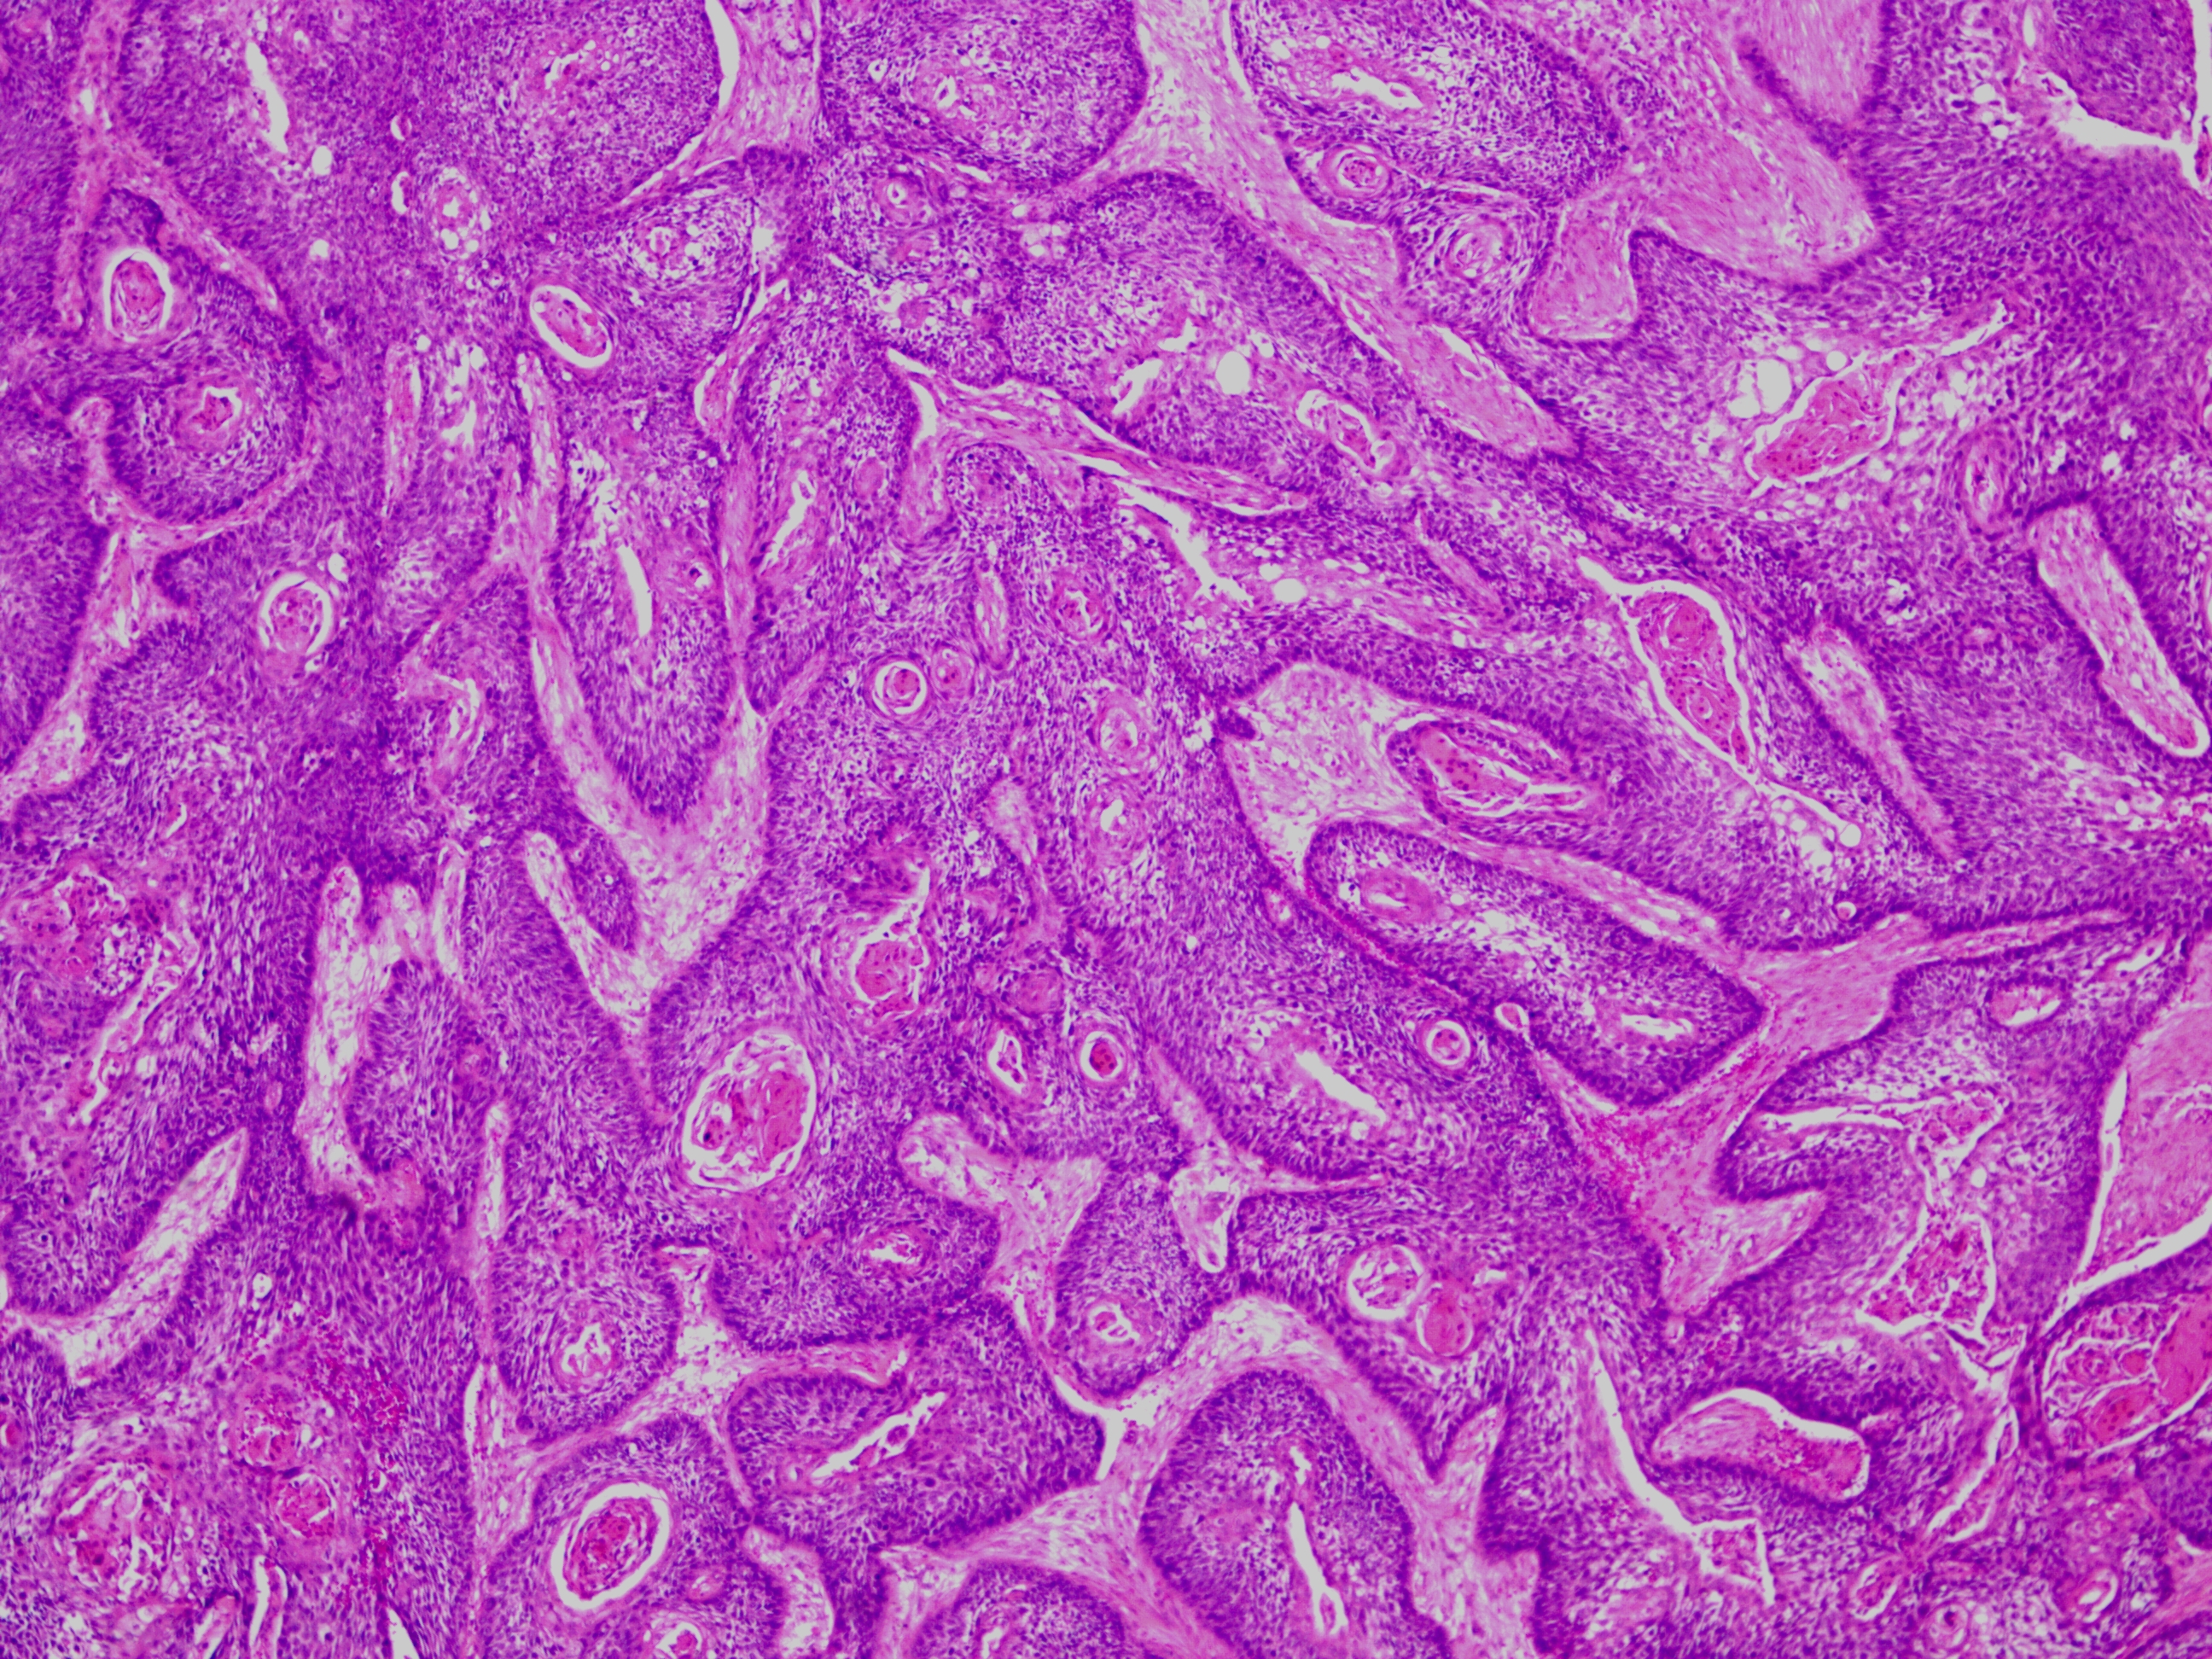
Above: 4x objective.
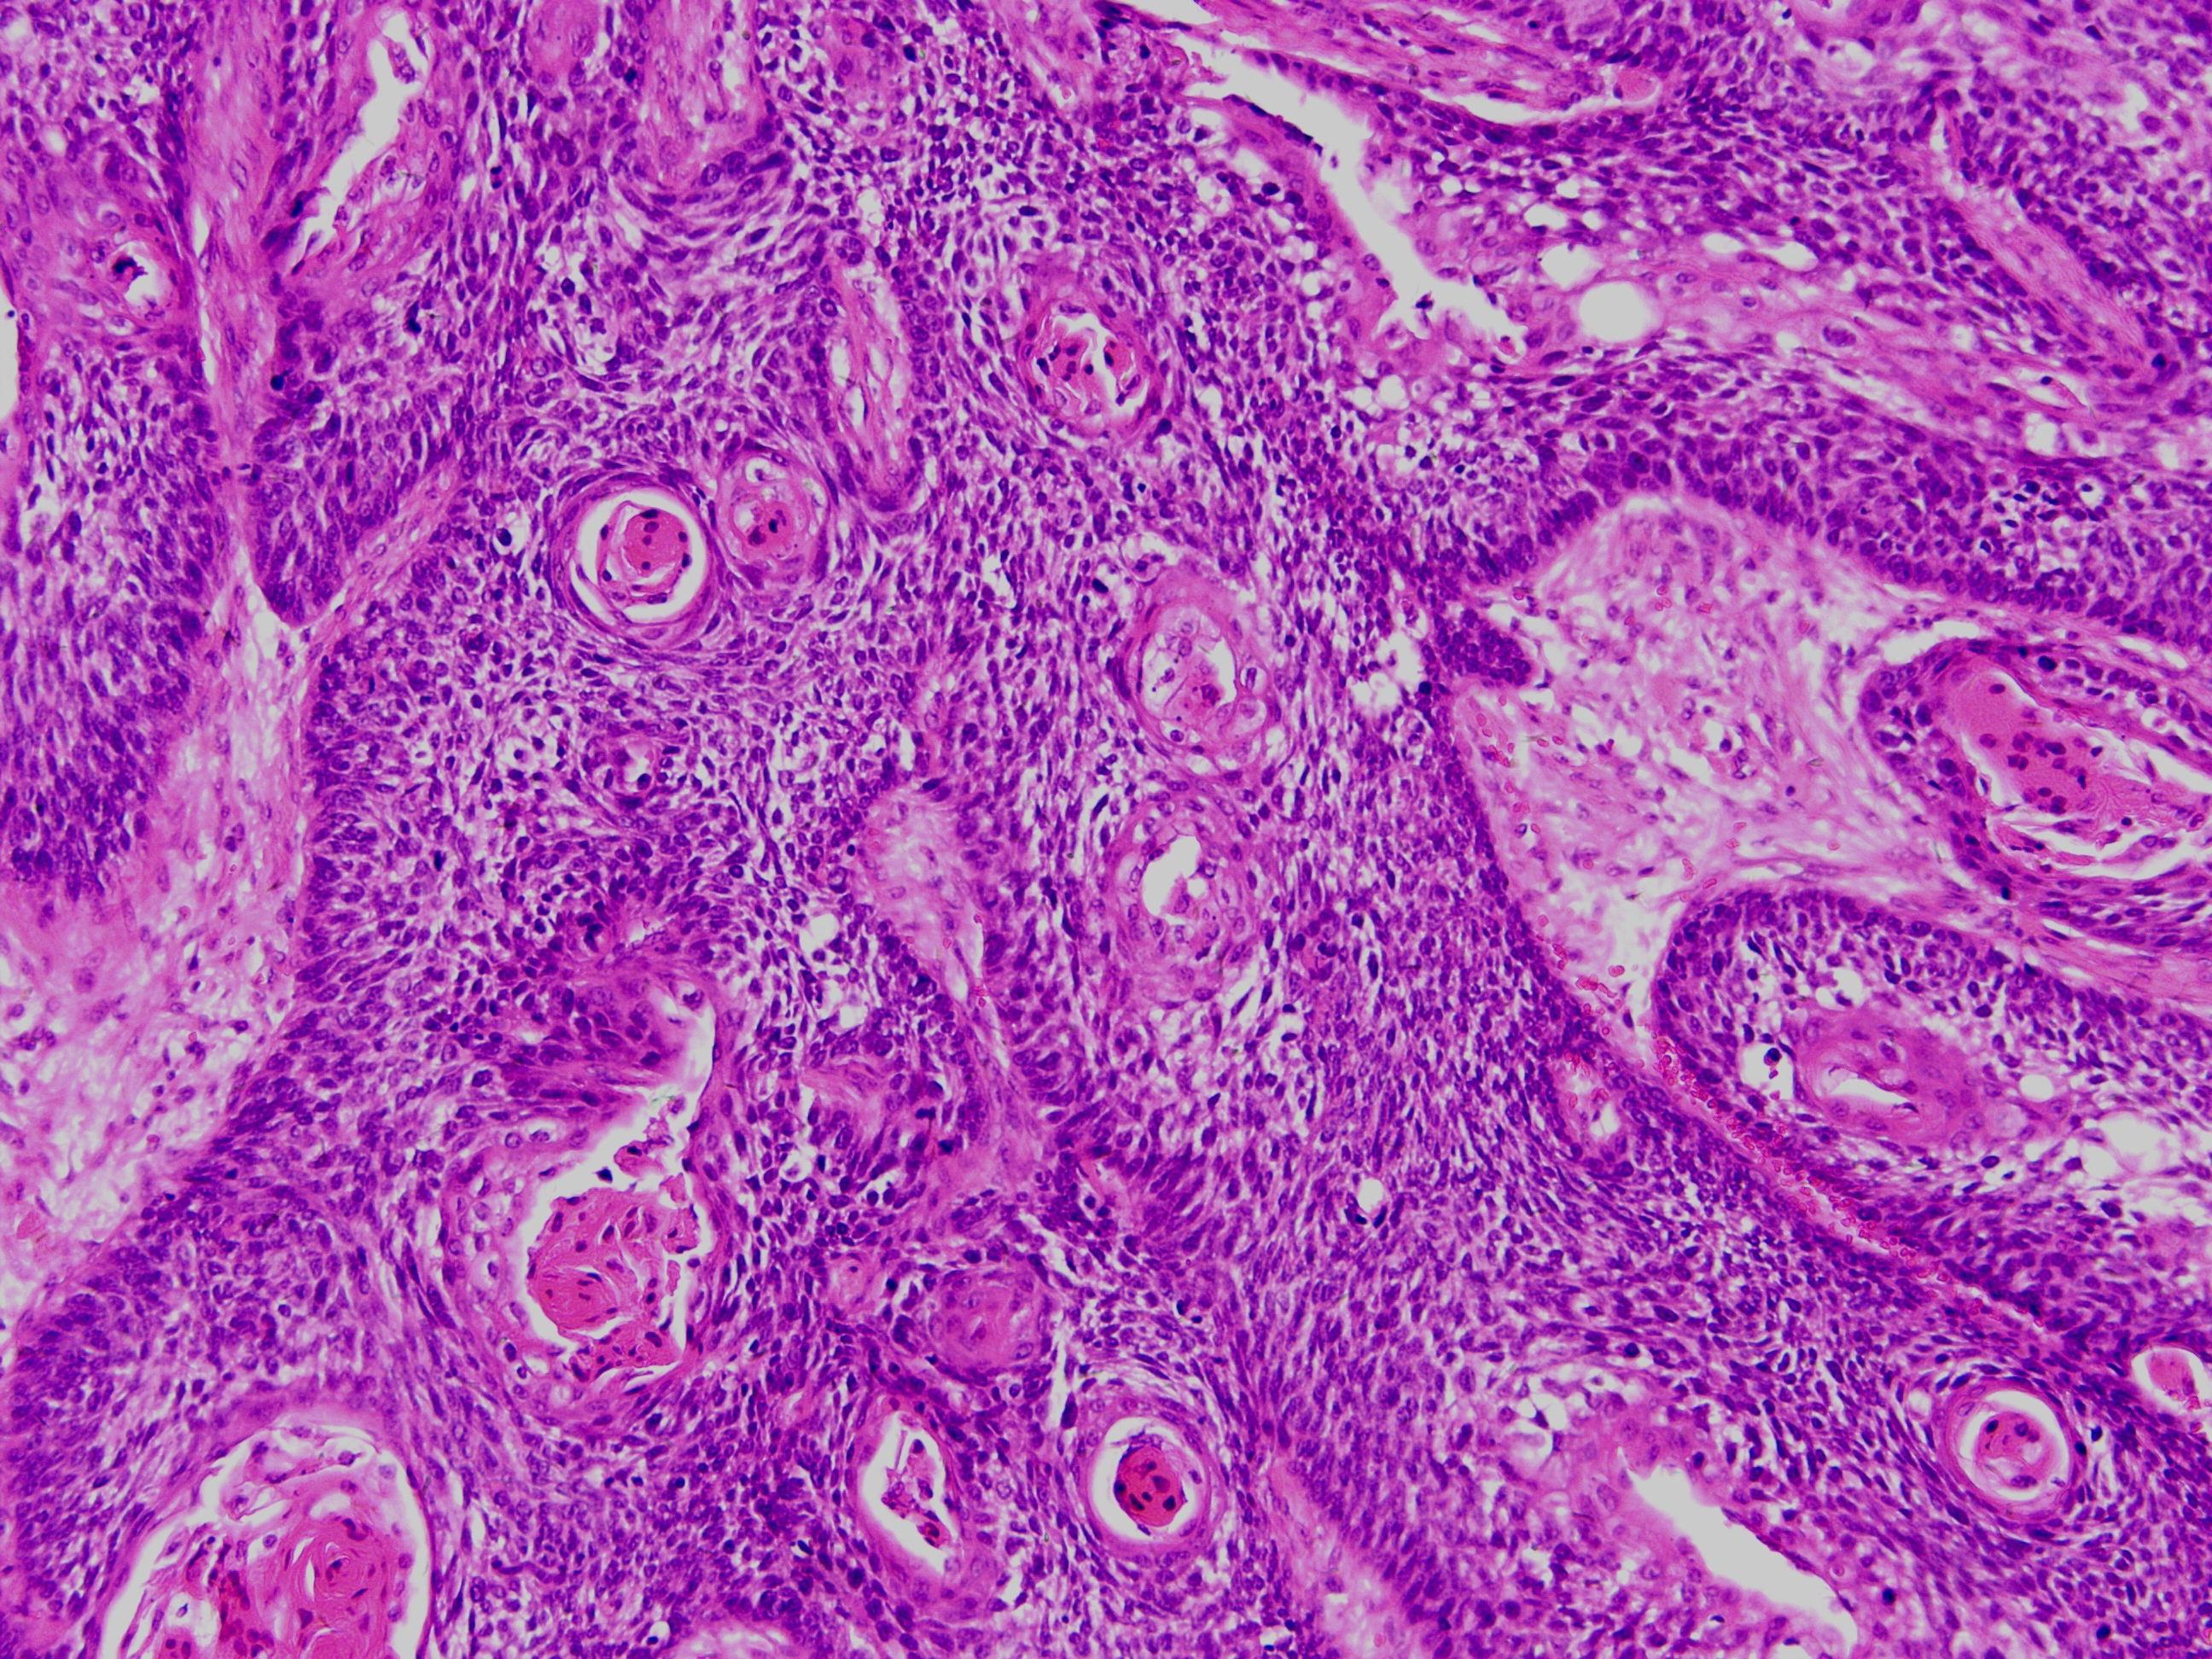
Above: 10x objective.
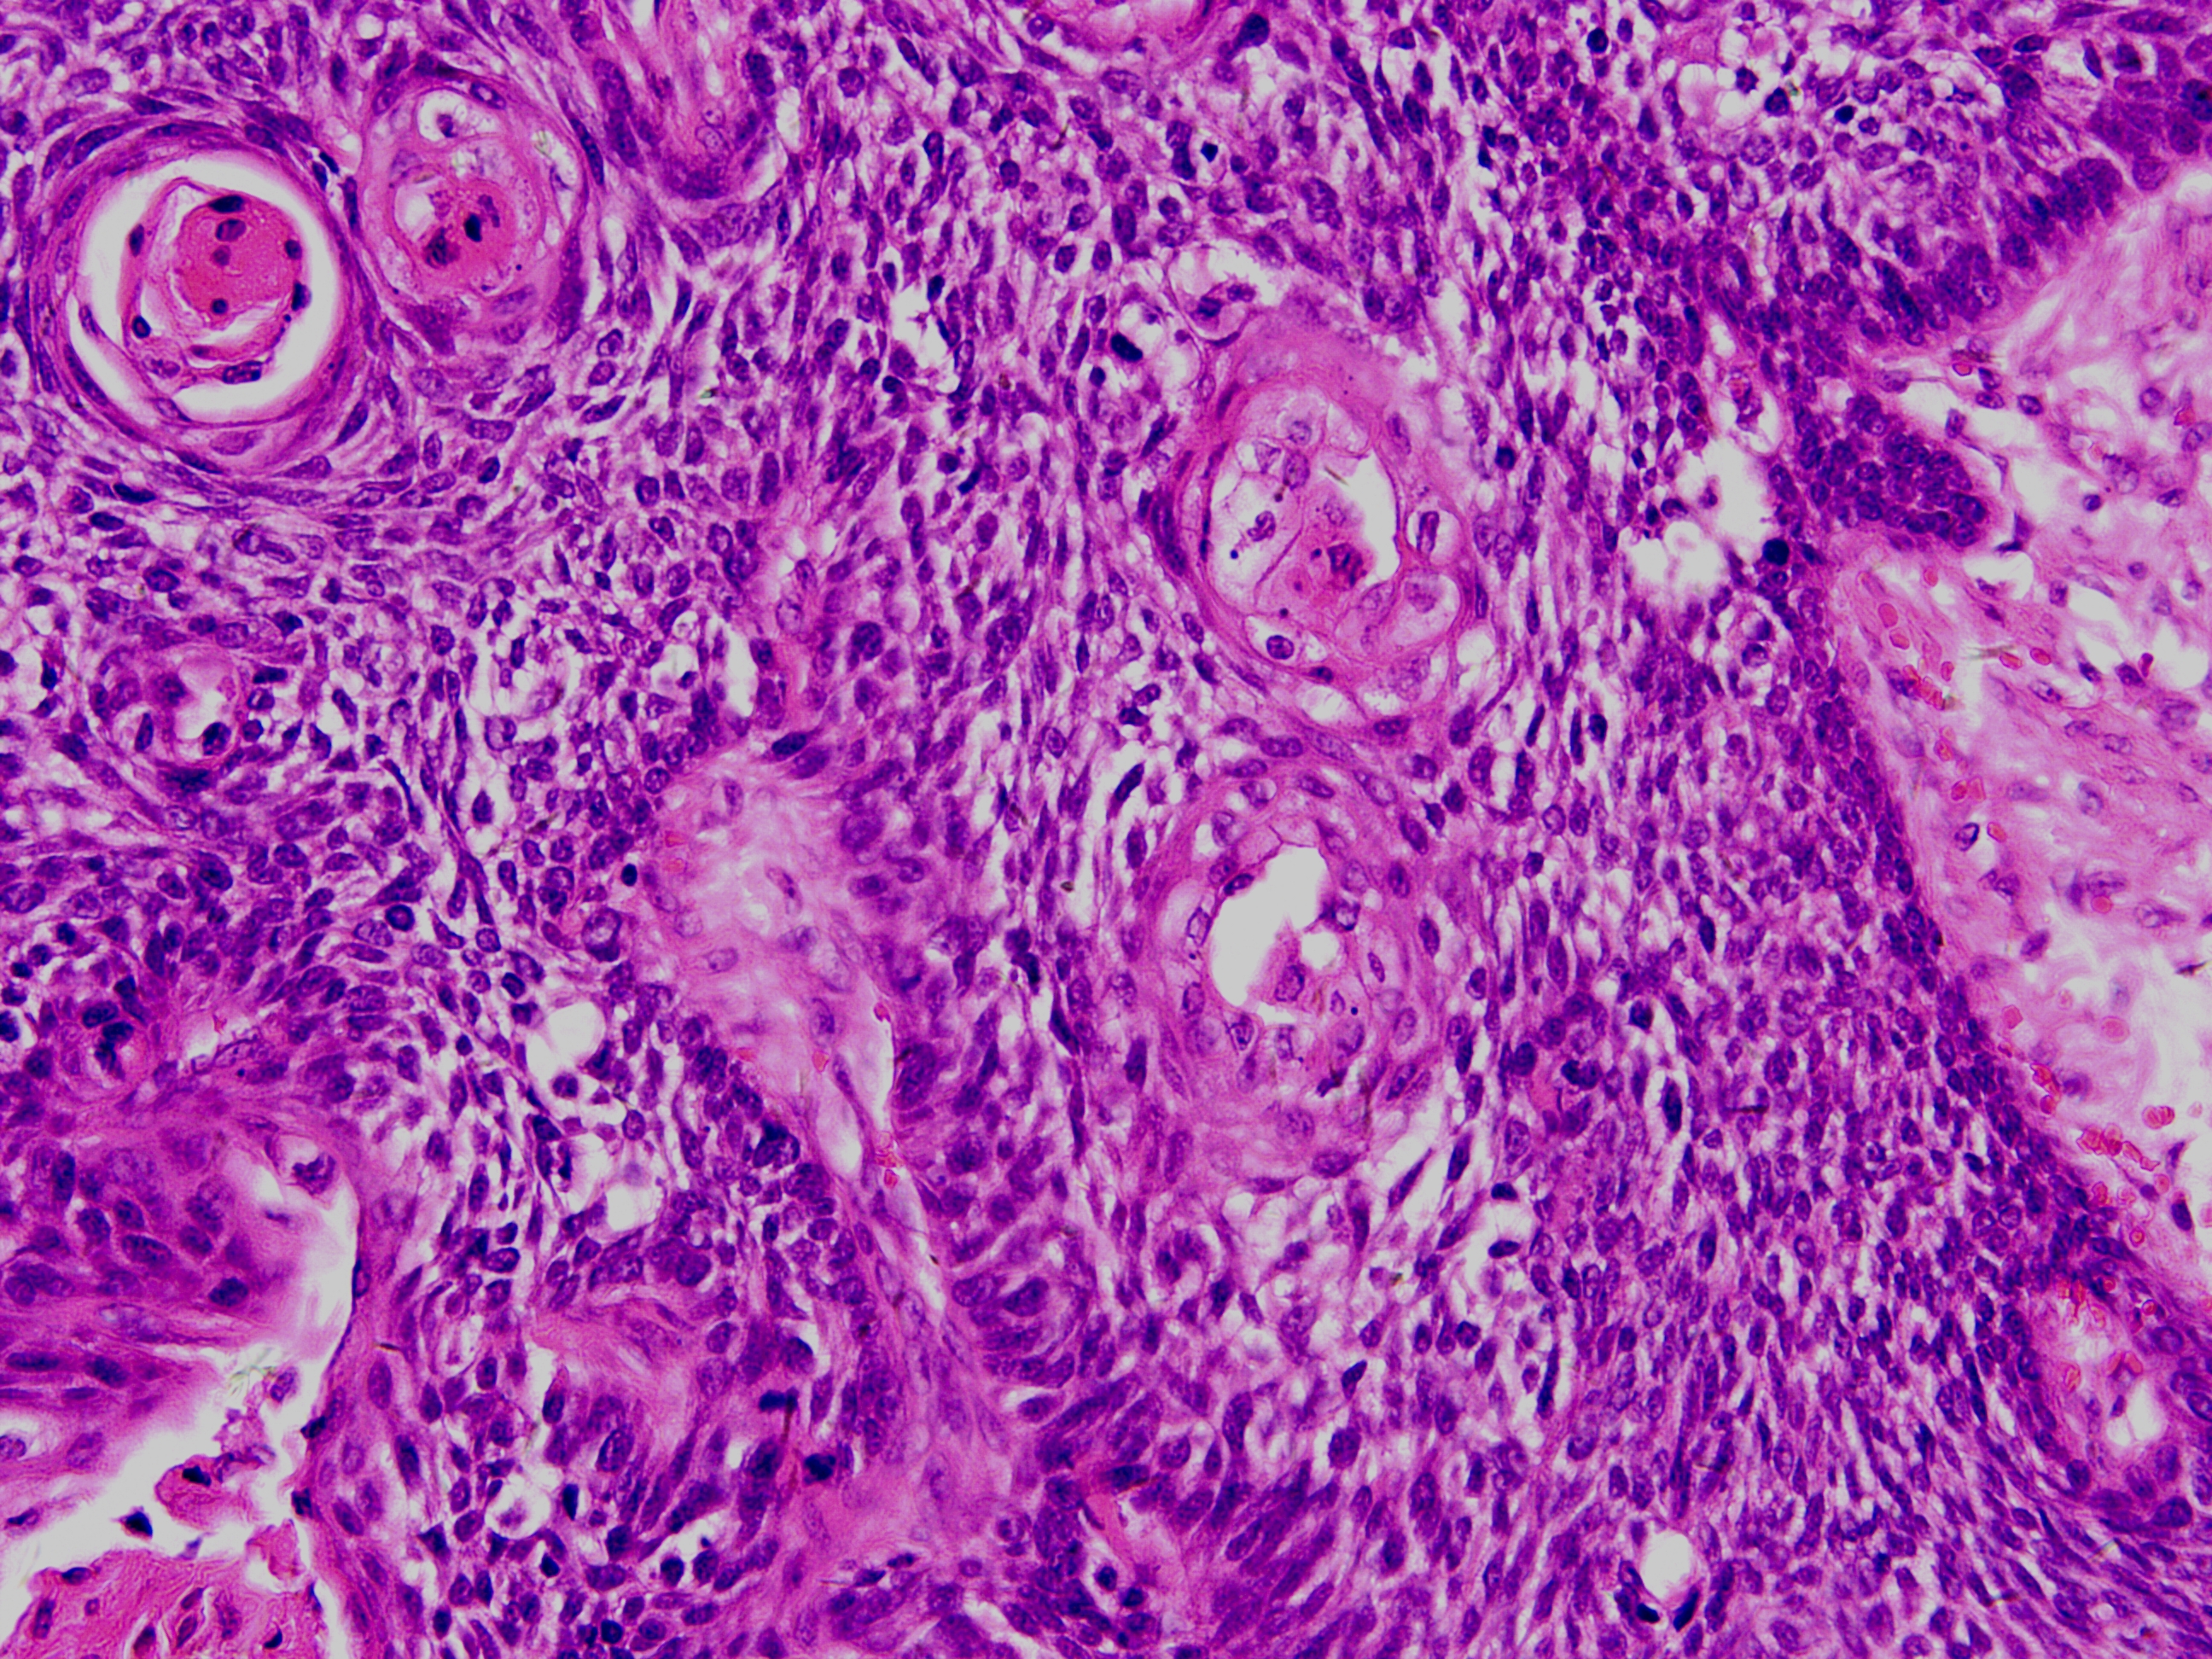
Above: 20x objective.
Light microscopy, hematoxylin and eosin stain, tissue from the oral cavity or oropharynx. In view is the core of the tumor.
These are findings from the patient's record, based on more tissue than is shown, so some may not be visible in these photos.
The patient's tumor was reported as moderately differentiated squamous cell carcinoma (G2). The record does not list perineural invasion (PNI) or vascular invasion. The surgical margin was recorded as clear of tumor.